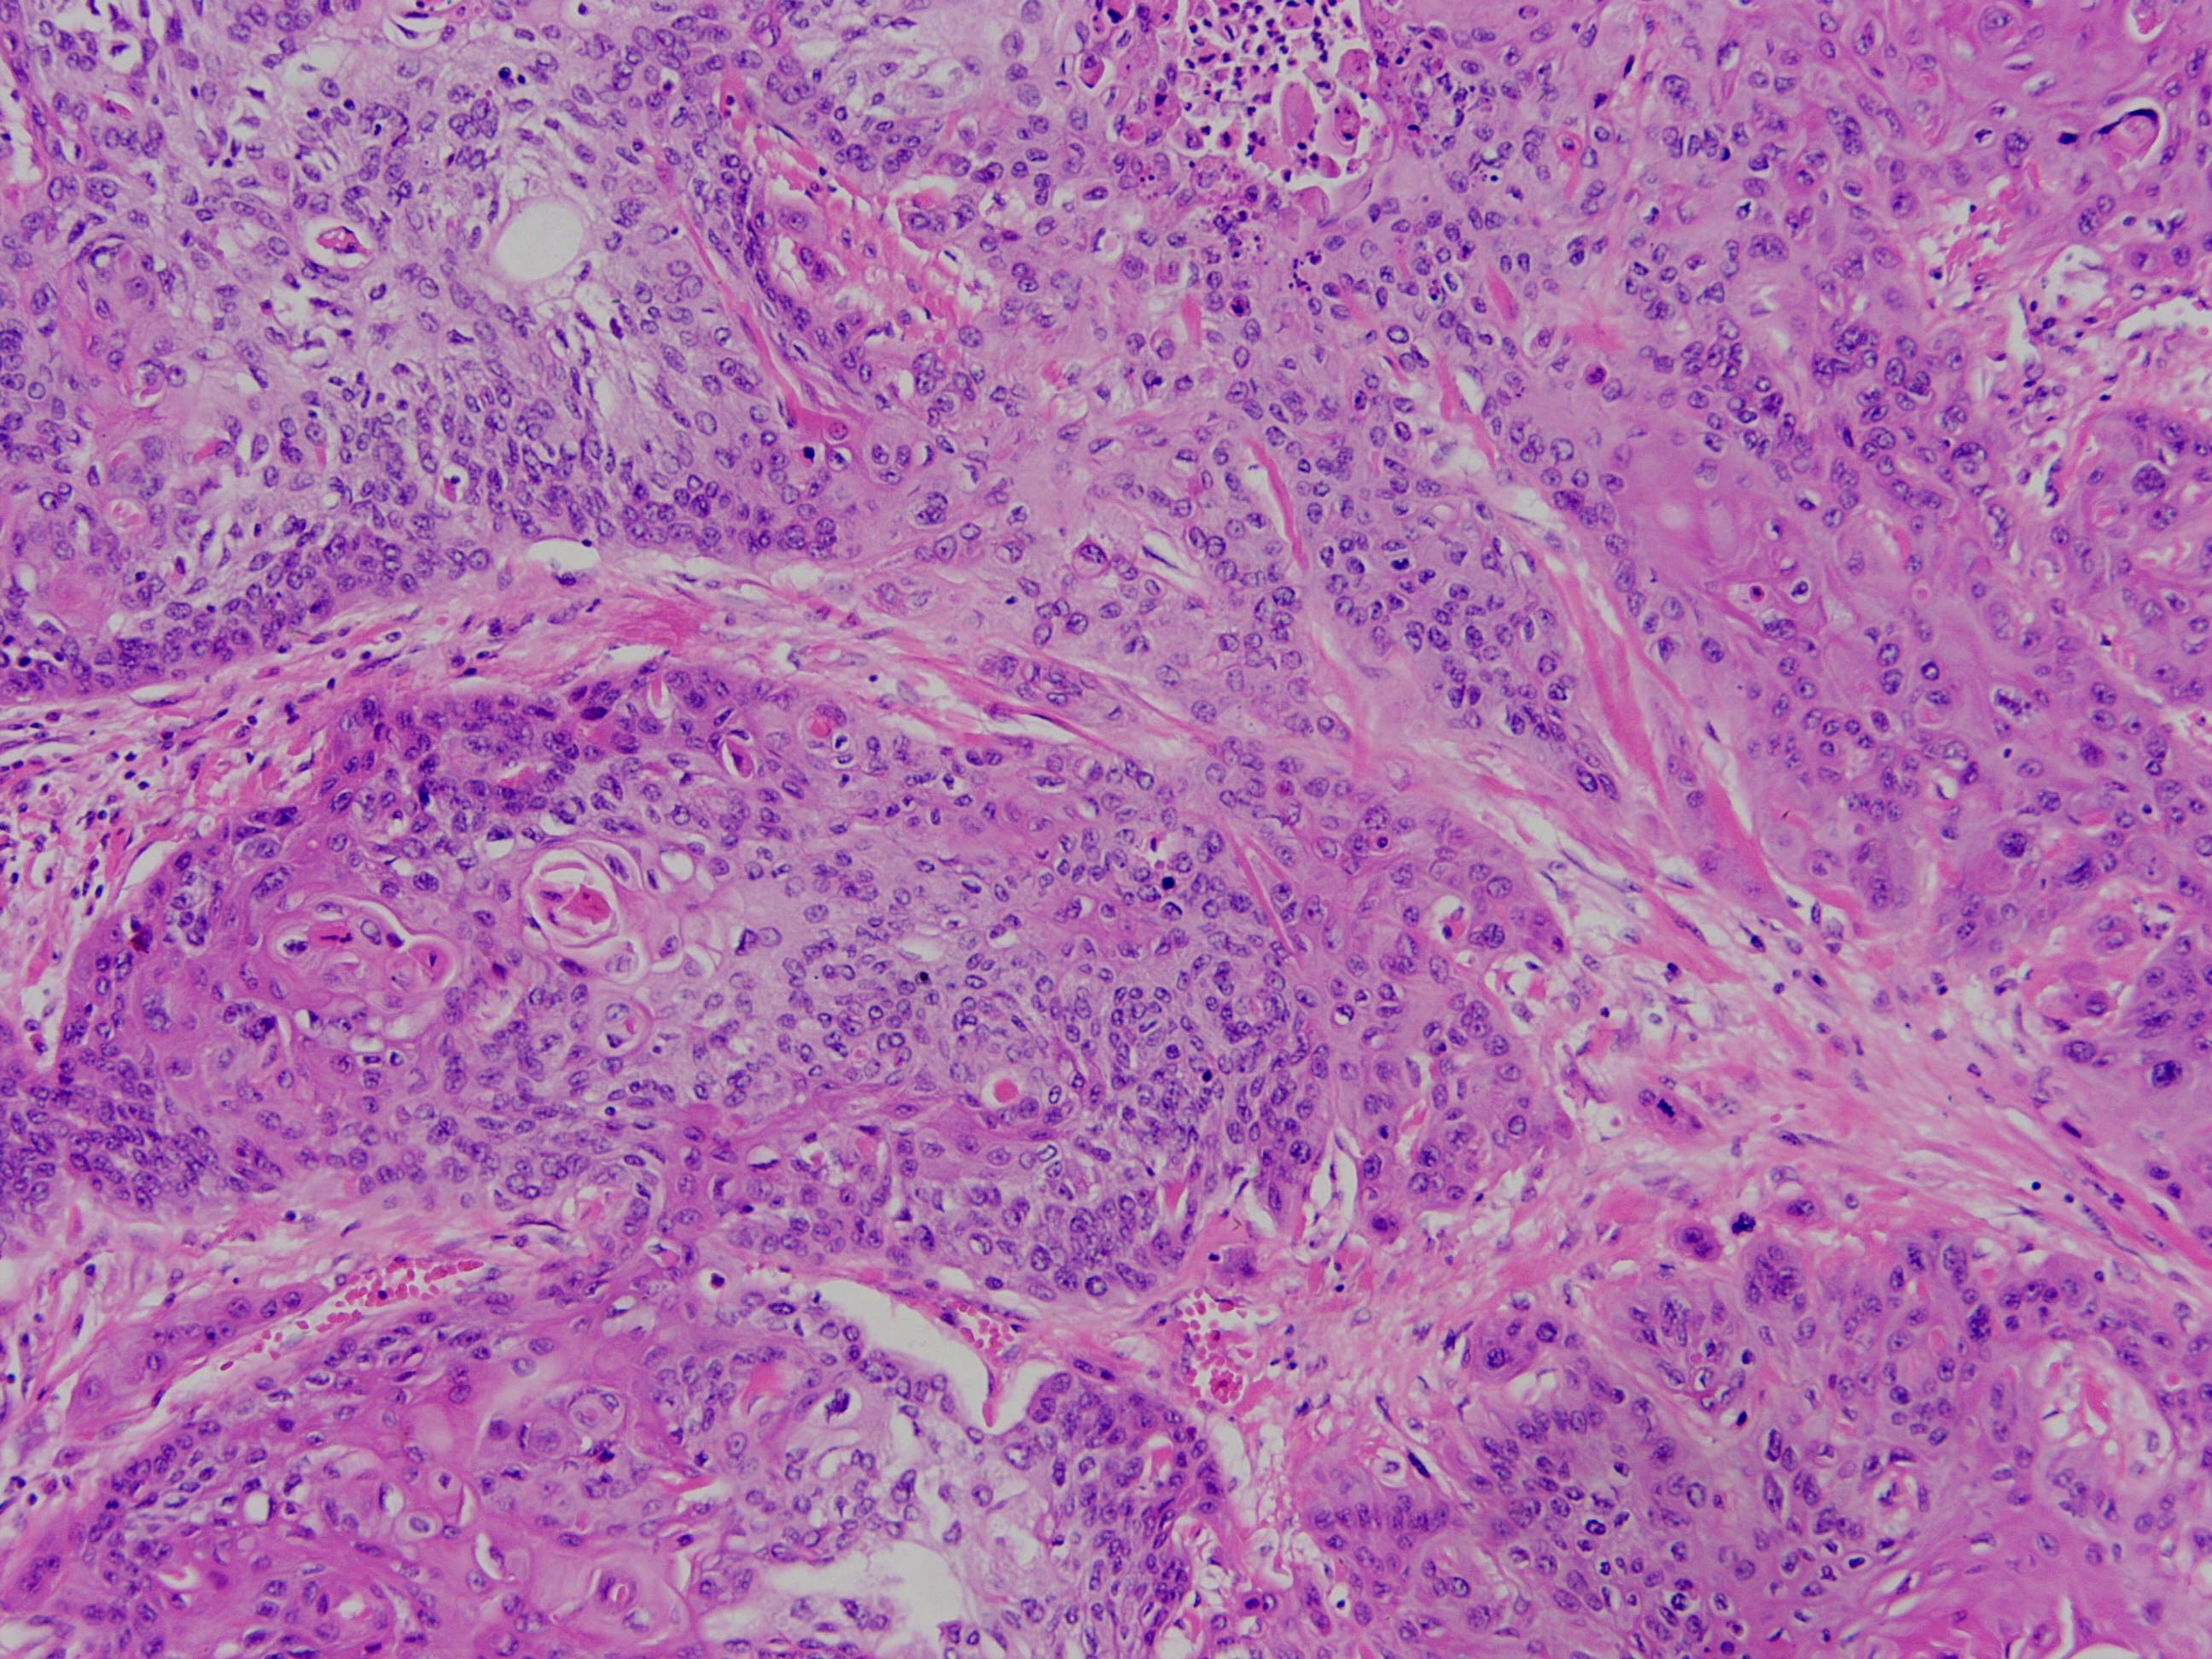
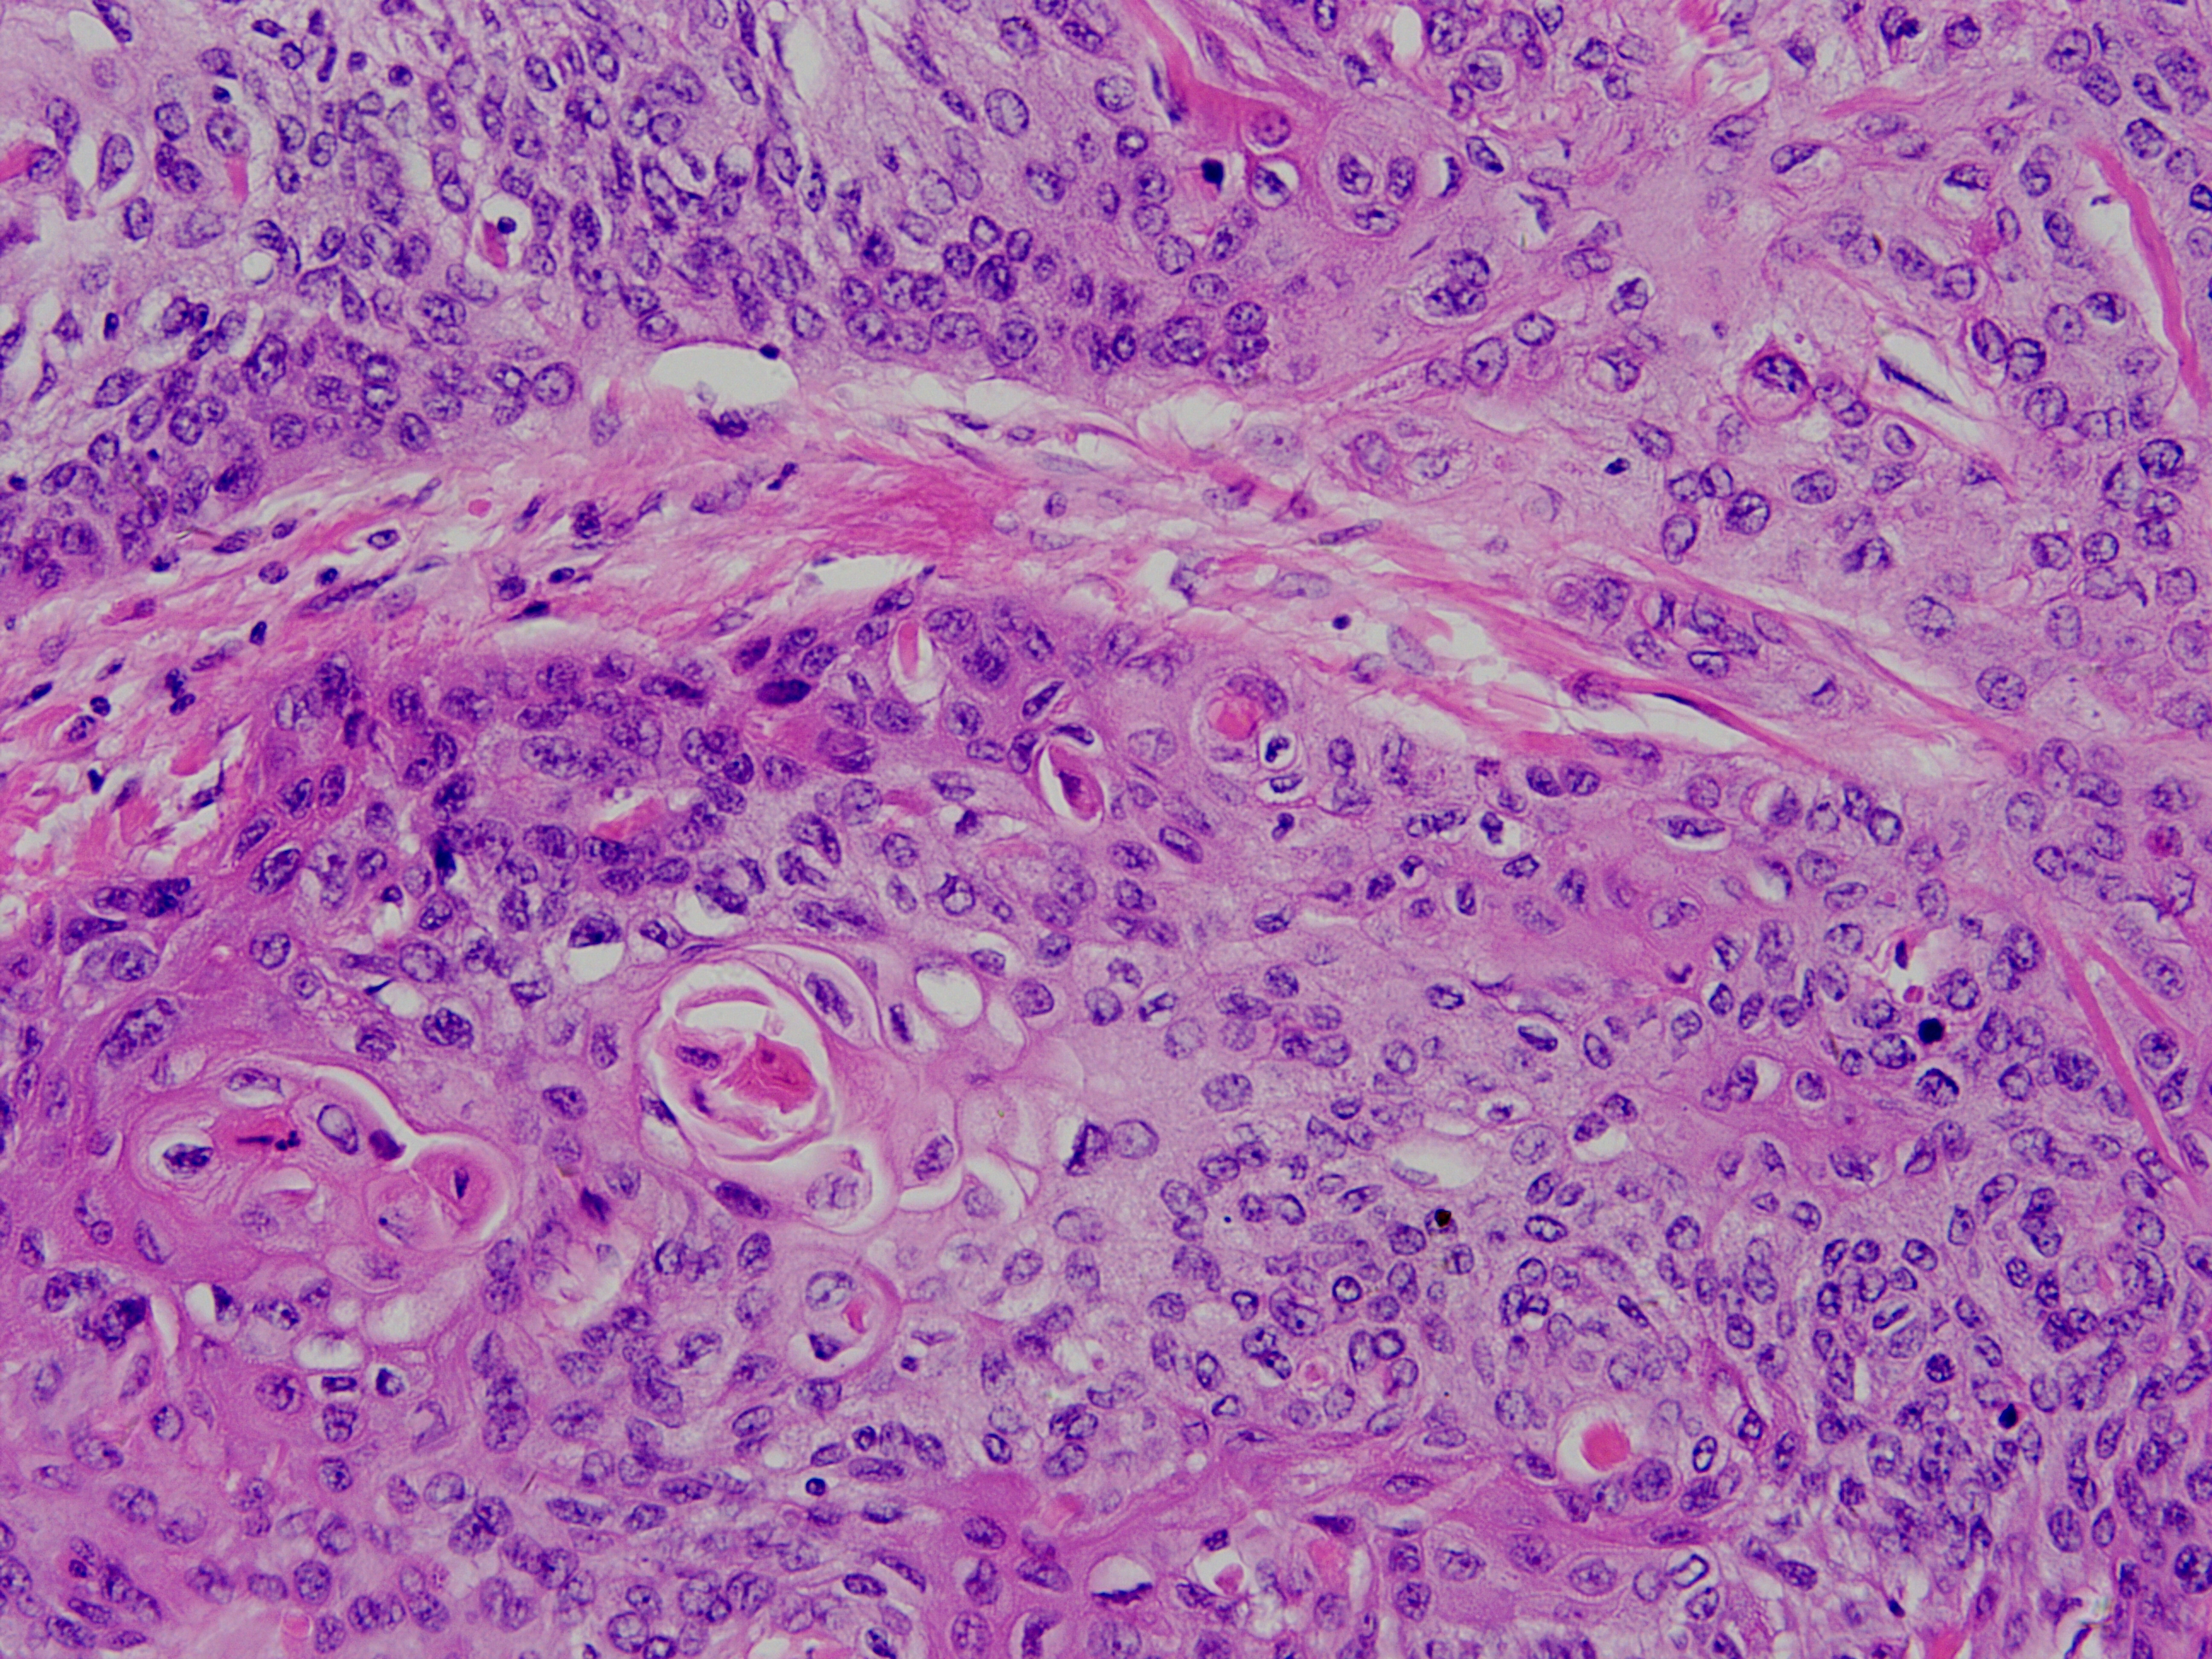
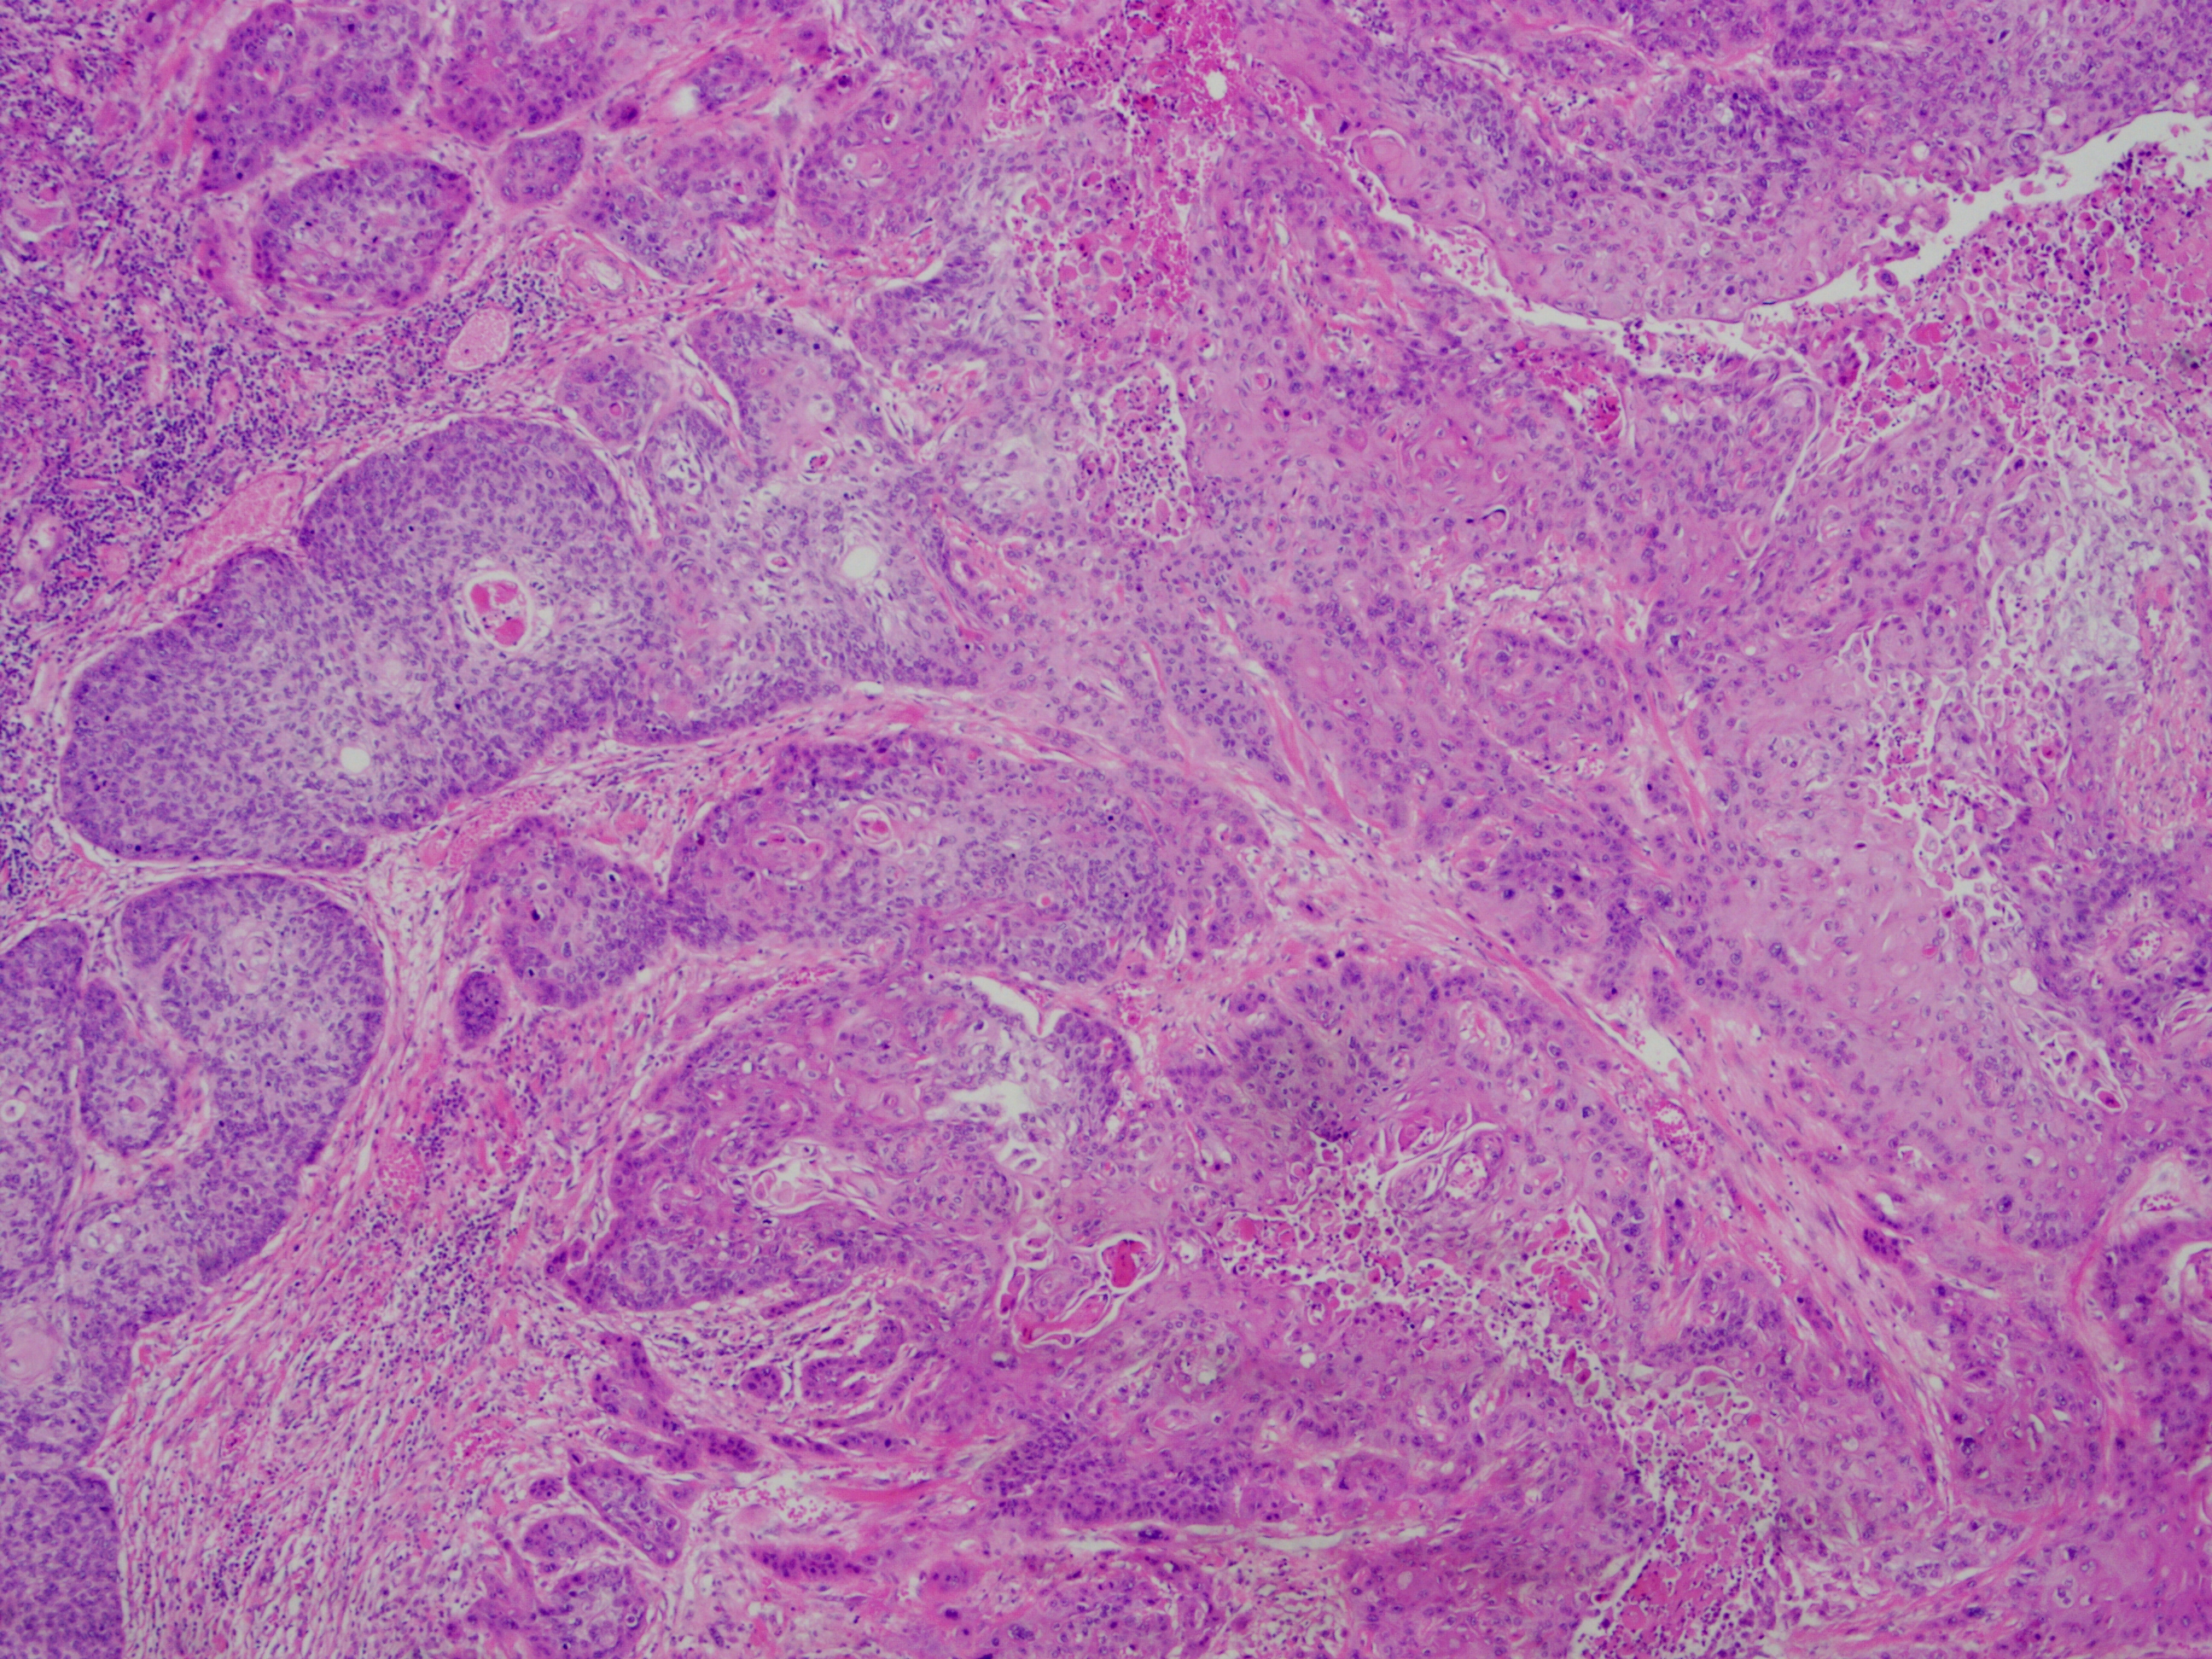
Histology of a lesion of the gingiva or jaw (H&E). The pathologist photographed the center of the lesion at ×100, ×200 and ×40, in that order.
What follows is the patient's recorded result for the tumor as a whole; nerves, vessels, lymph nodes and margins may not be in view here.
{
  "diagnosis": "oral squamous cell carcinoma",
  "differentiation": "moderately differentiated",
  "recorded_in_chart": {
    "vascular_invasion": false,
    "perineural_invasion": false,
    "lymph_node_metastasis": false,
    "resection_margin": "negative"
  }
}